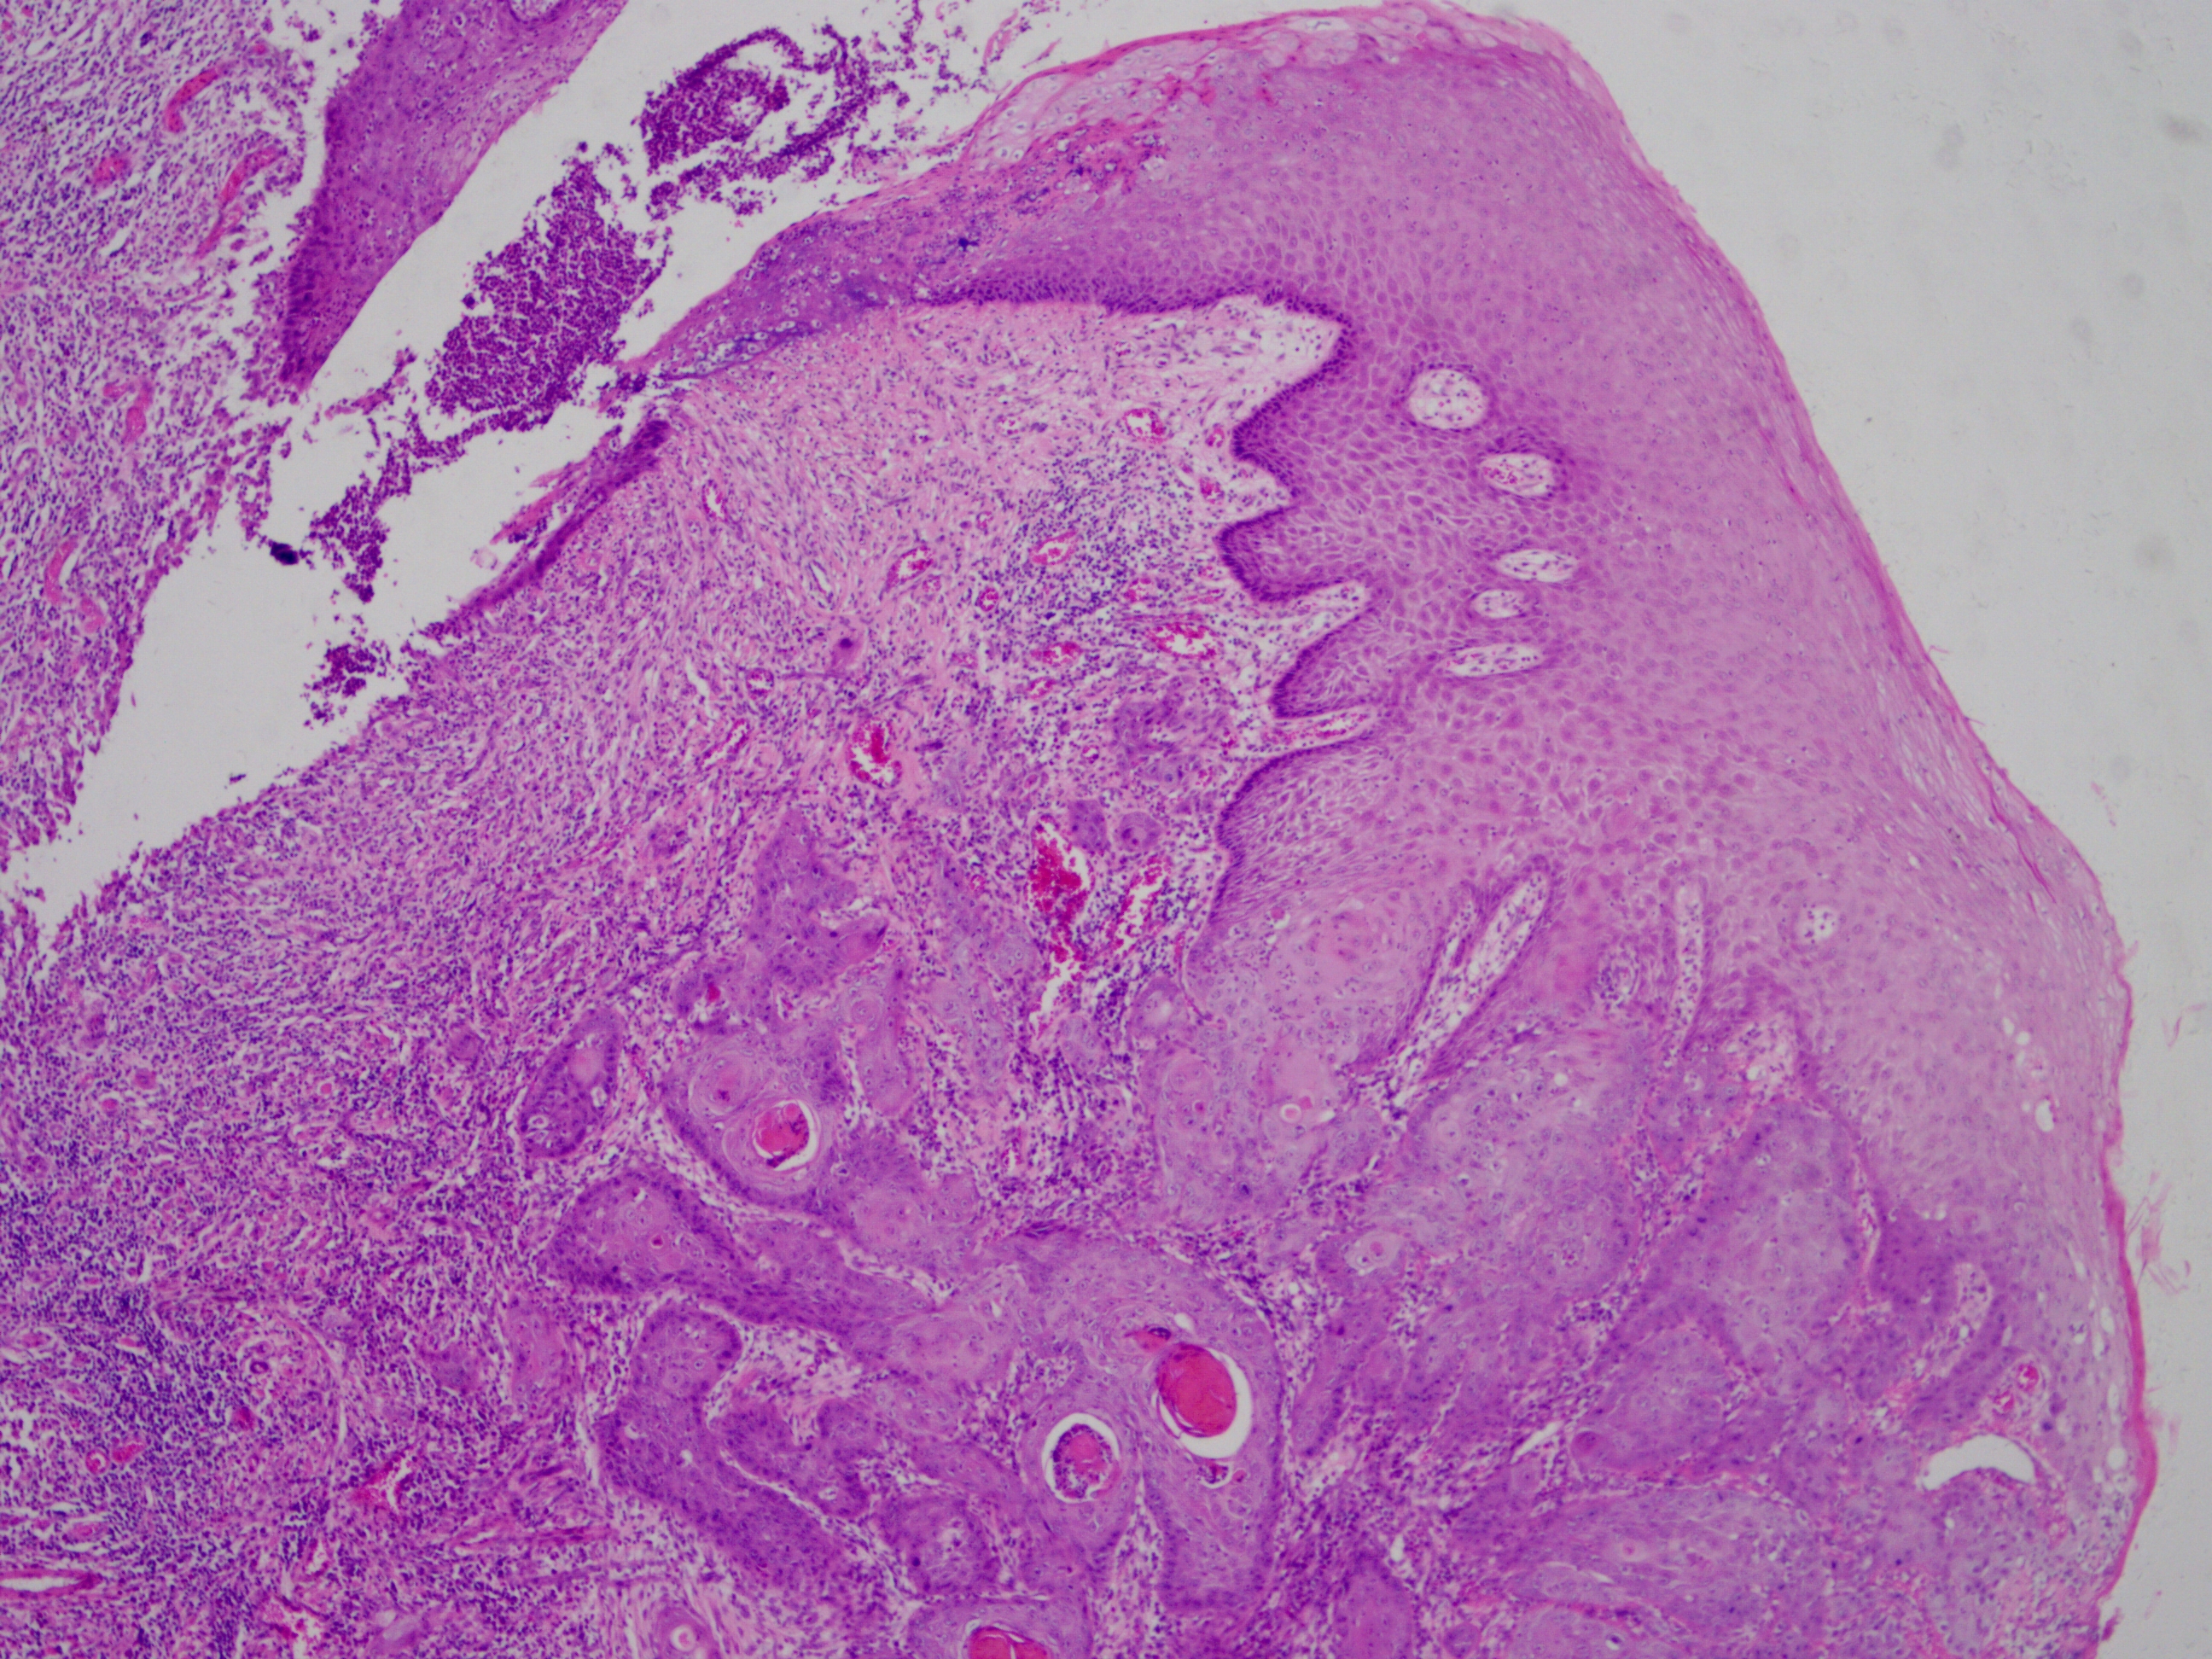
Above: original magnification x40.
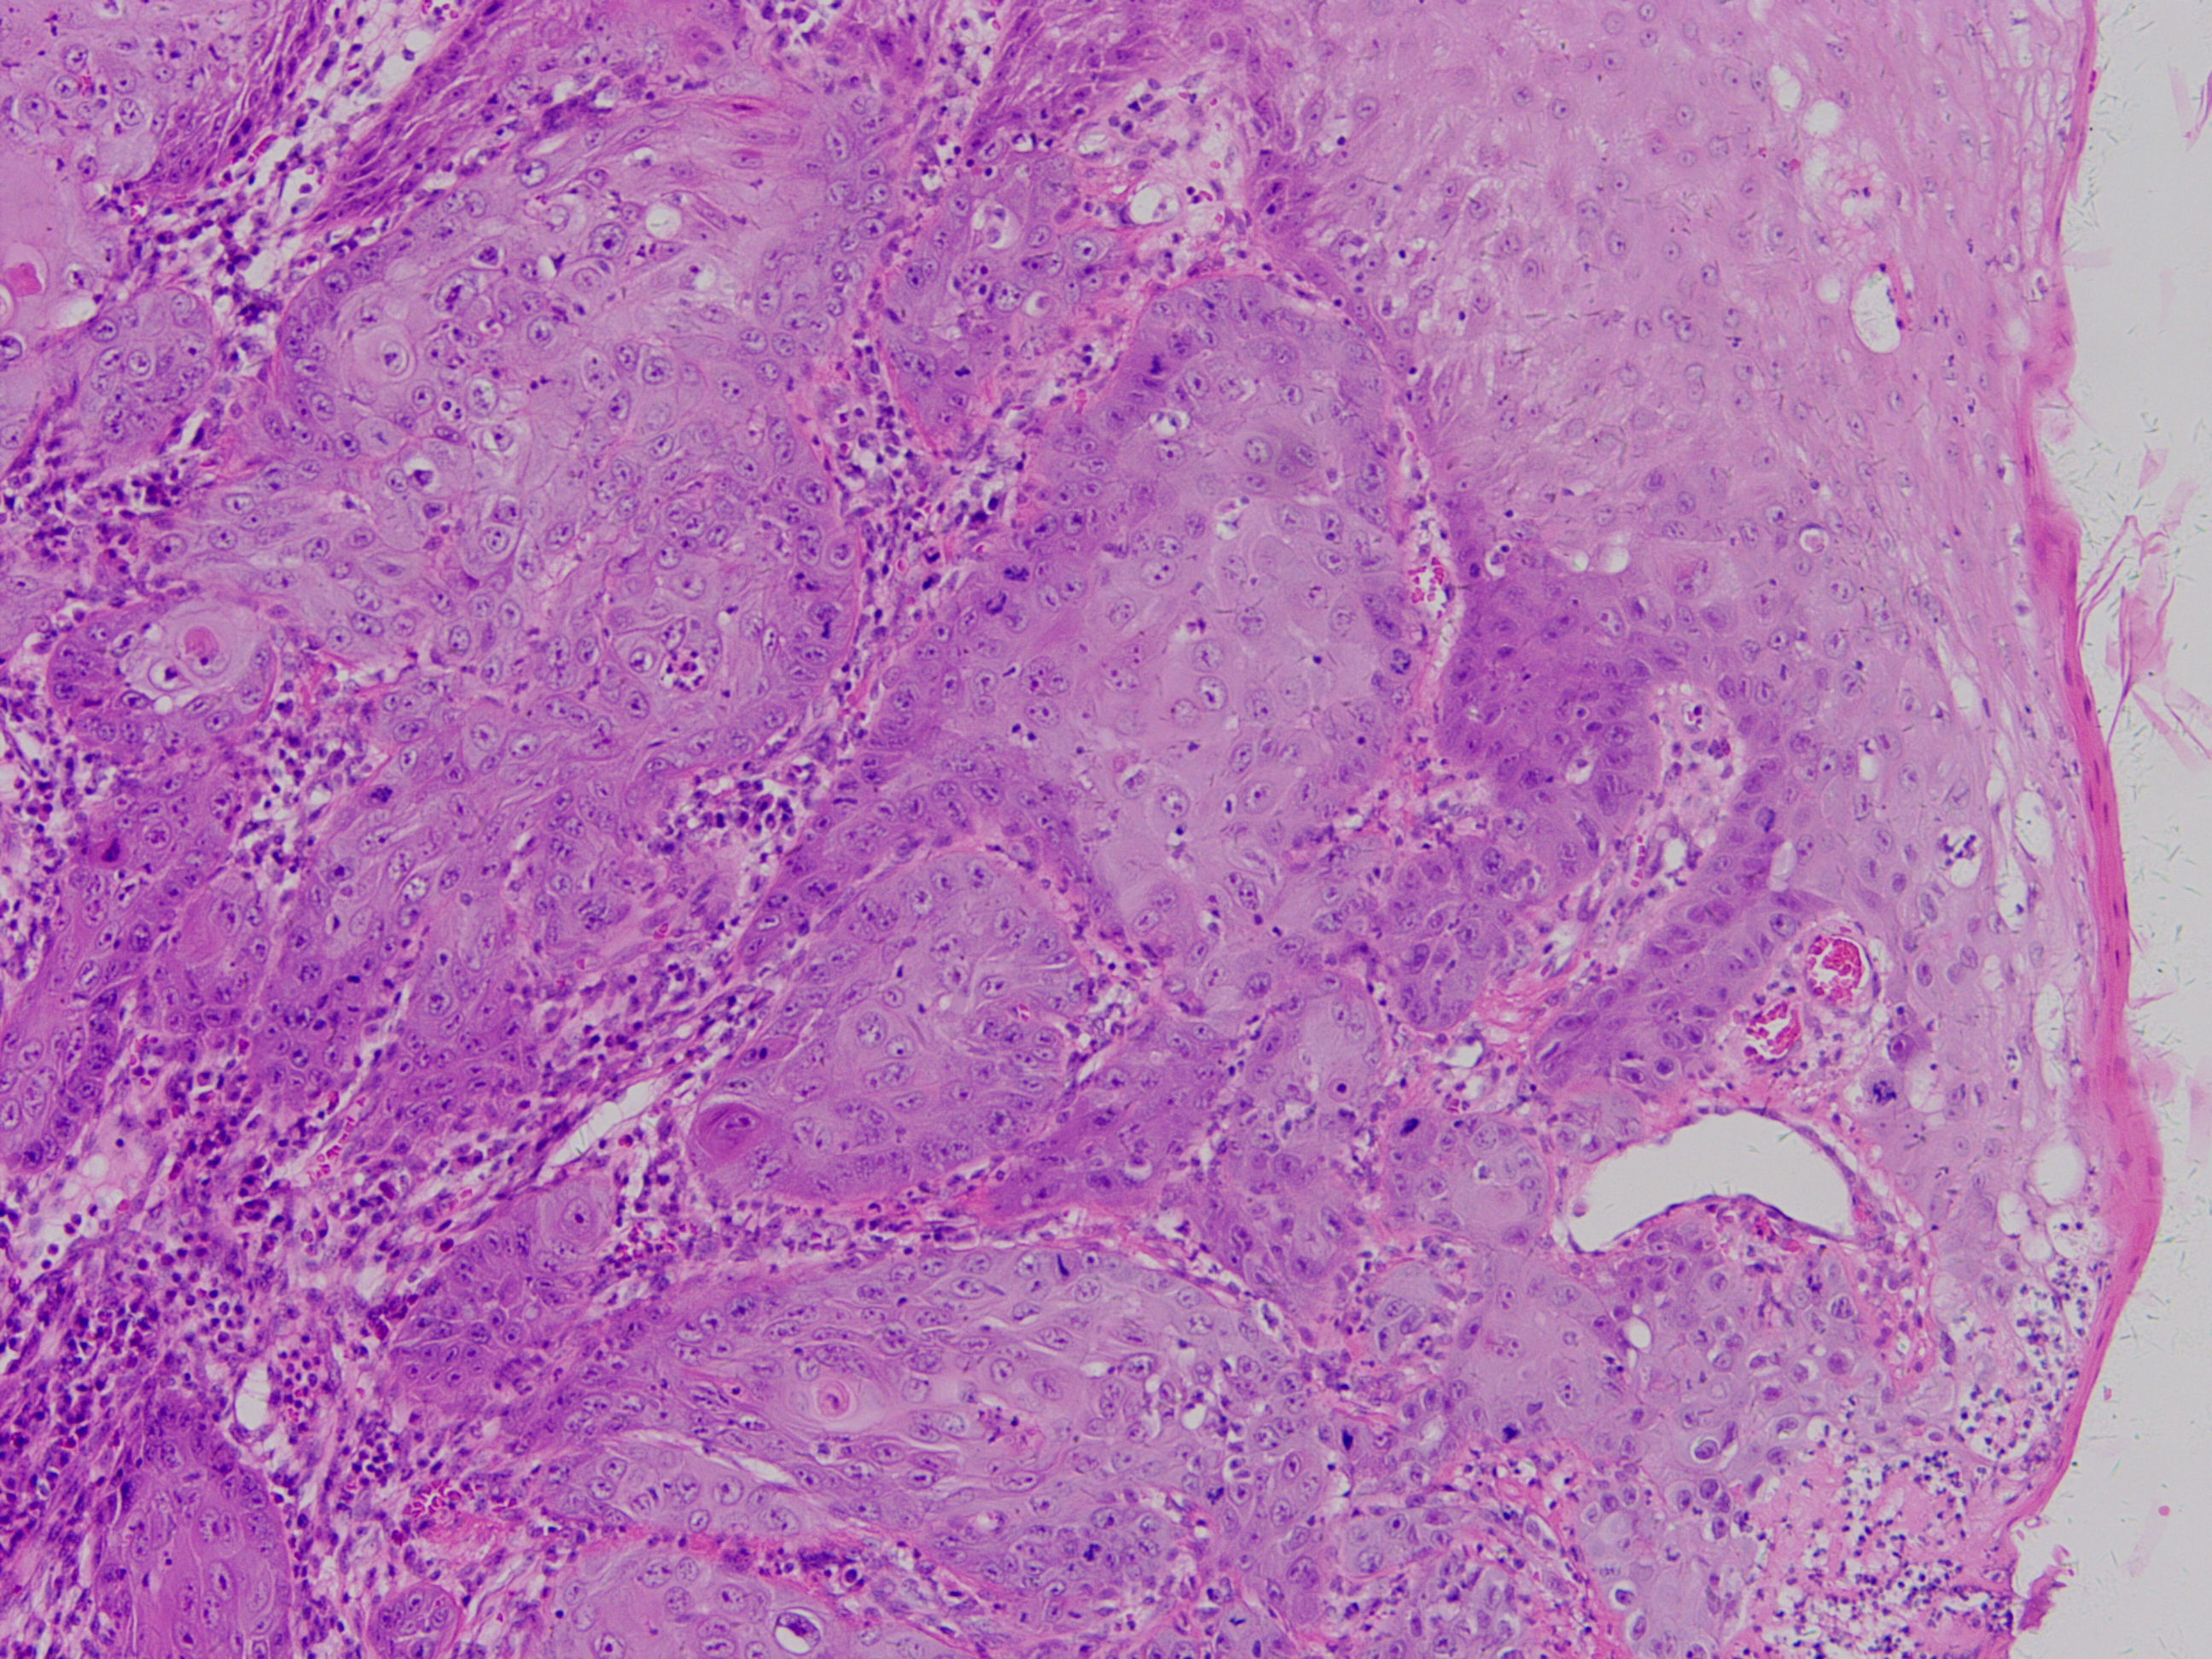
Above: original magnification x100.
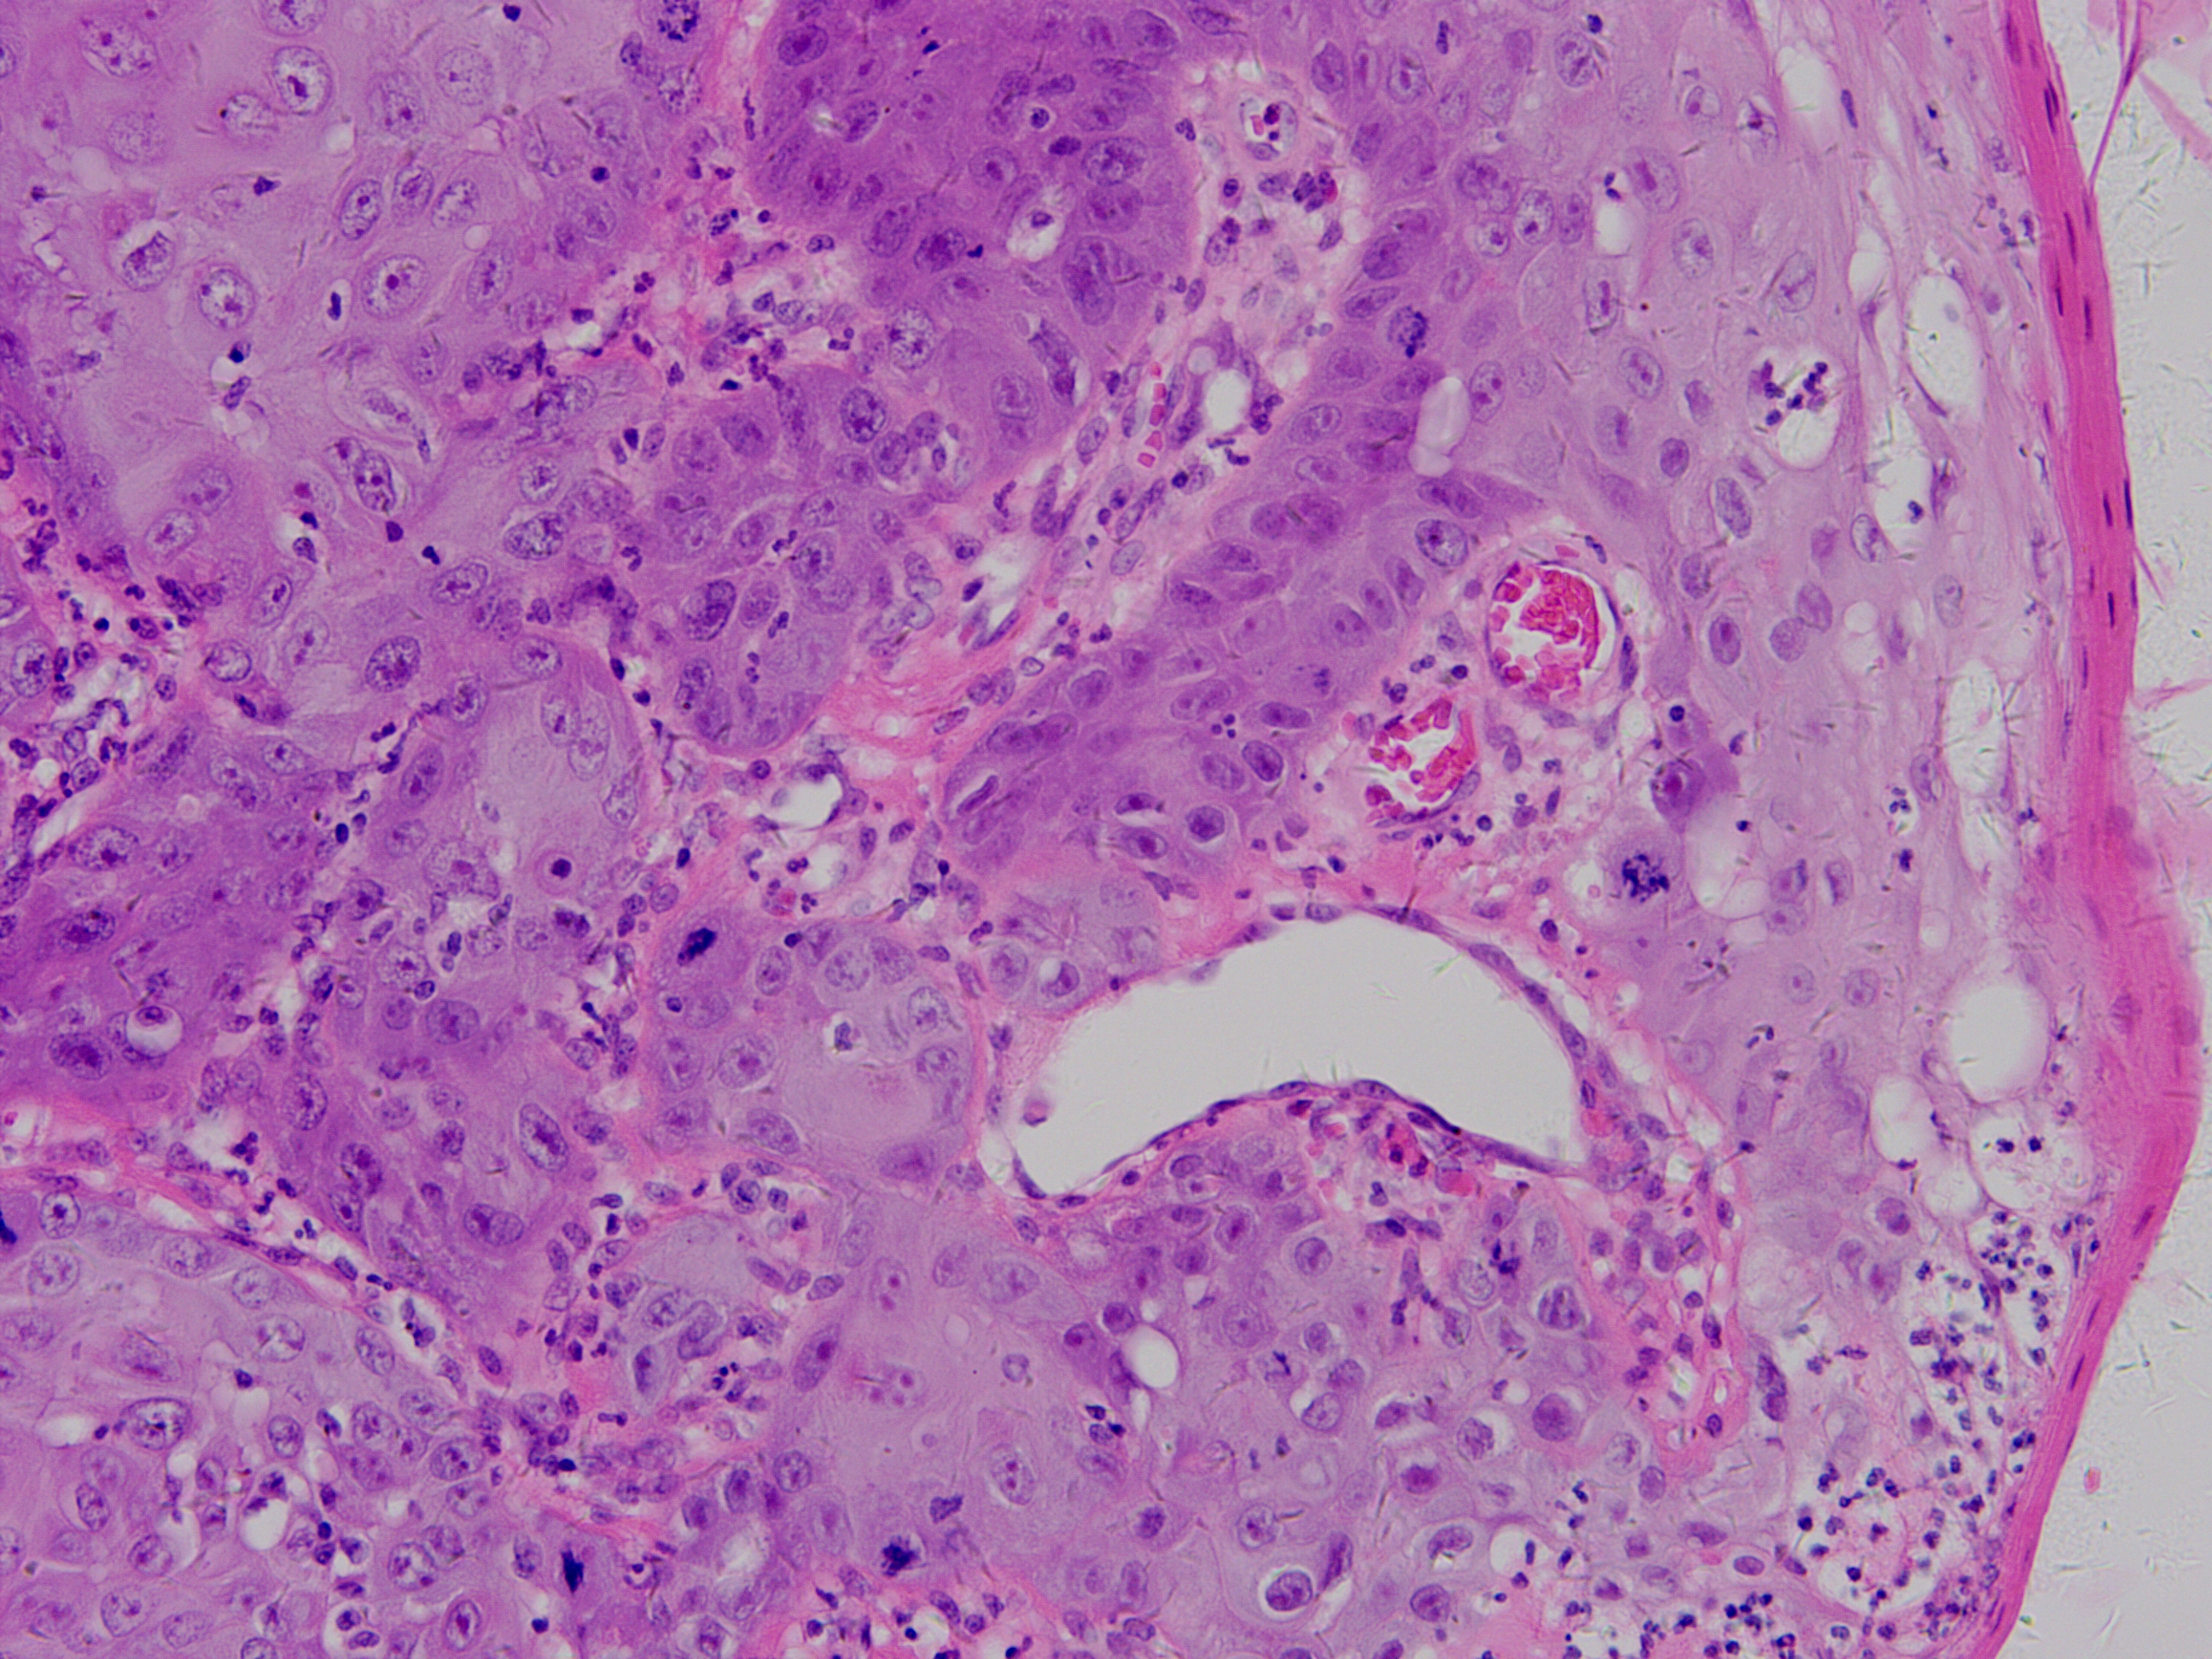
Above: original magnification x200.
Three microscope photos: a lesion removed from the tongue, stained with H&E, showing the lesion.
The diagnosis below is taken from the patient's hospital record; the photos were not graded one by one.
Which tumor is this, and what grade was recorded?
Moderately differentiated squamous cell carcinoma (G2).